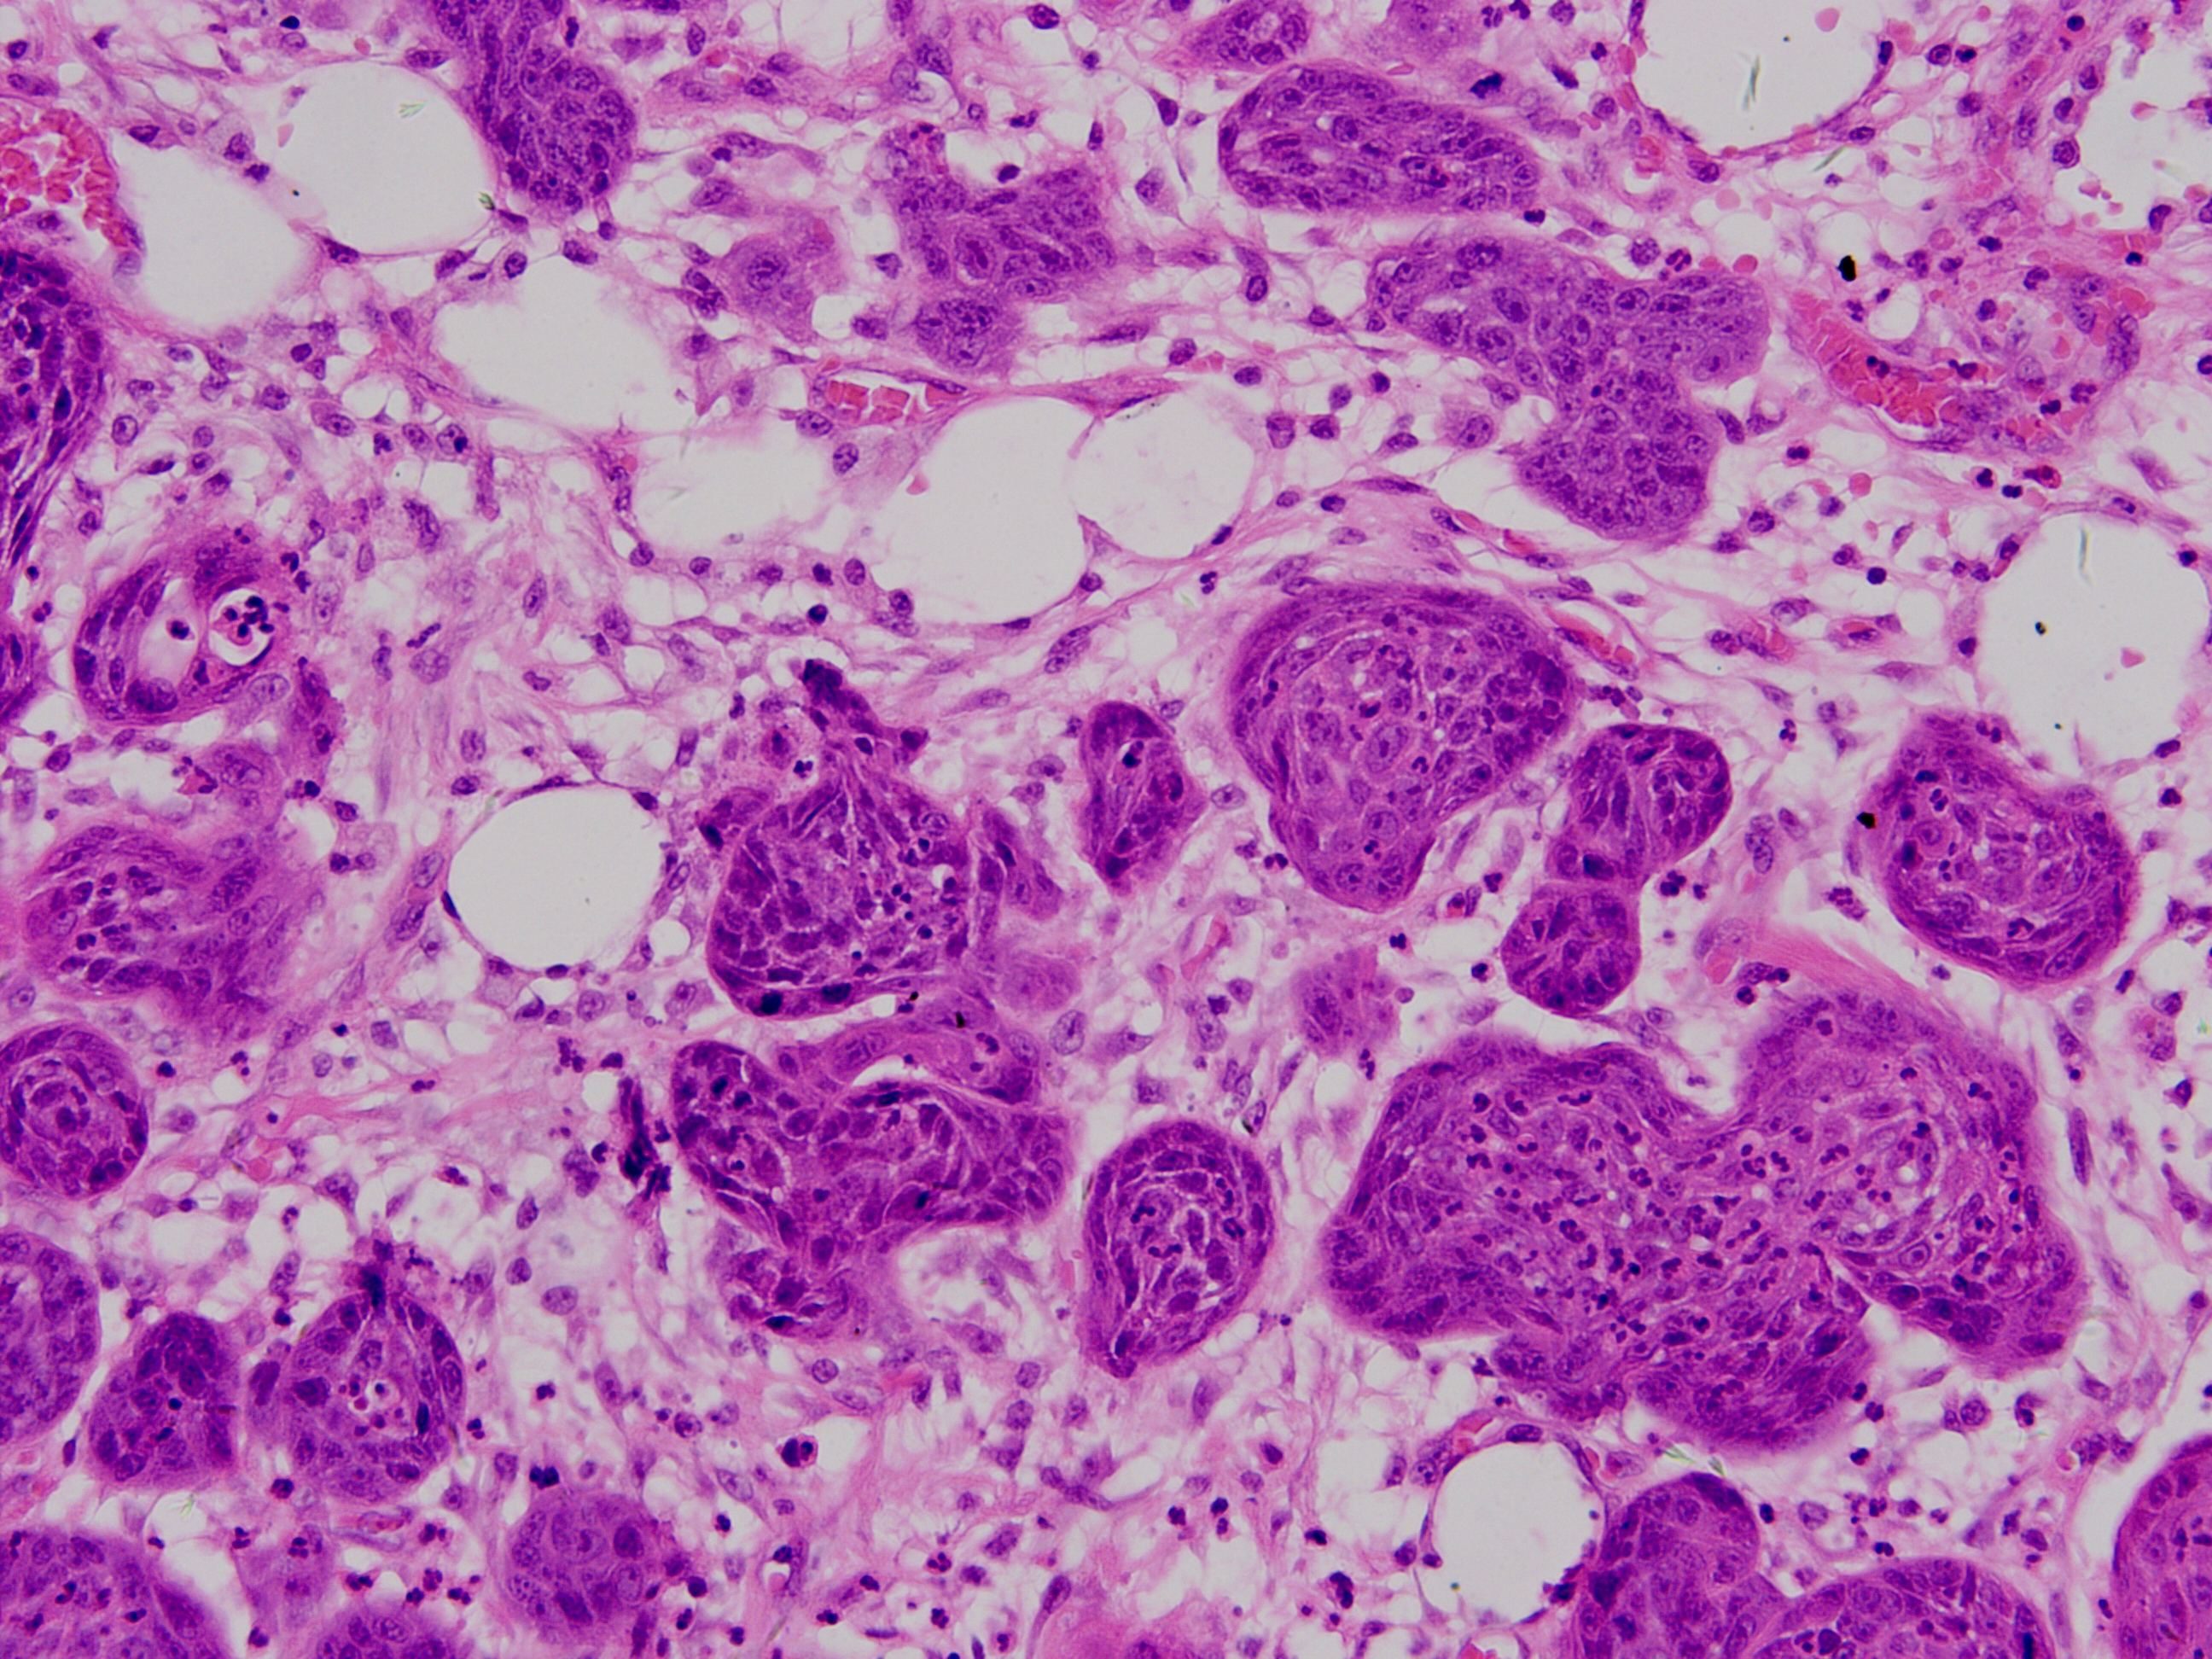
Above: ×200.
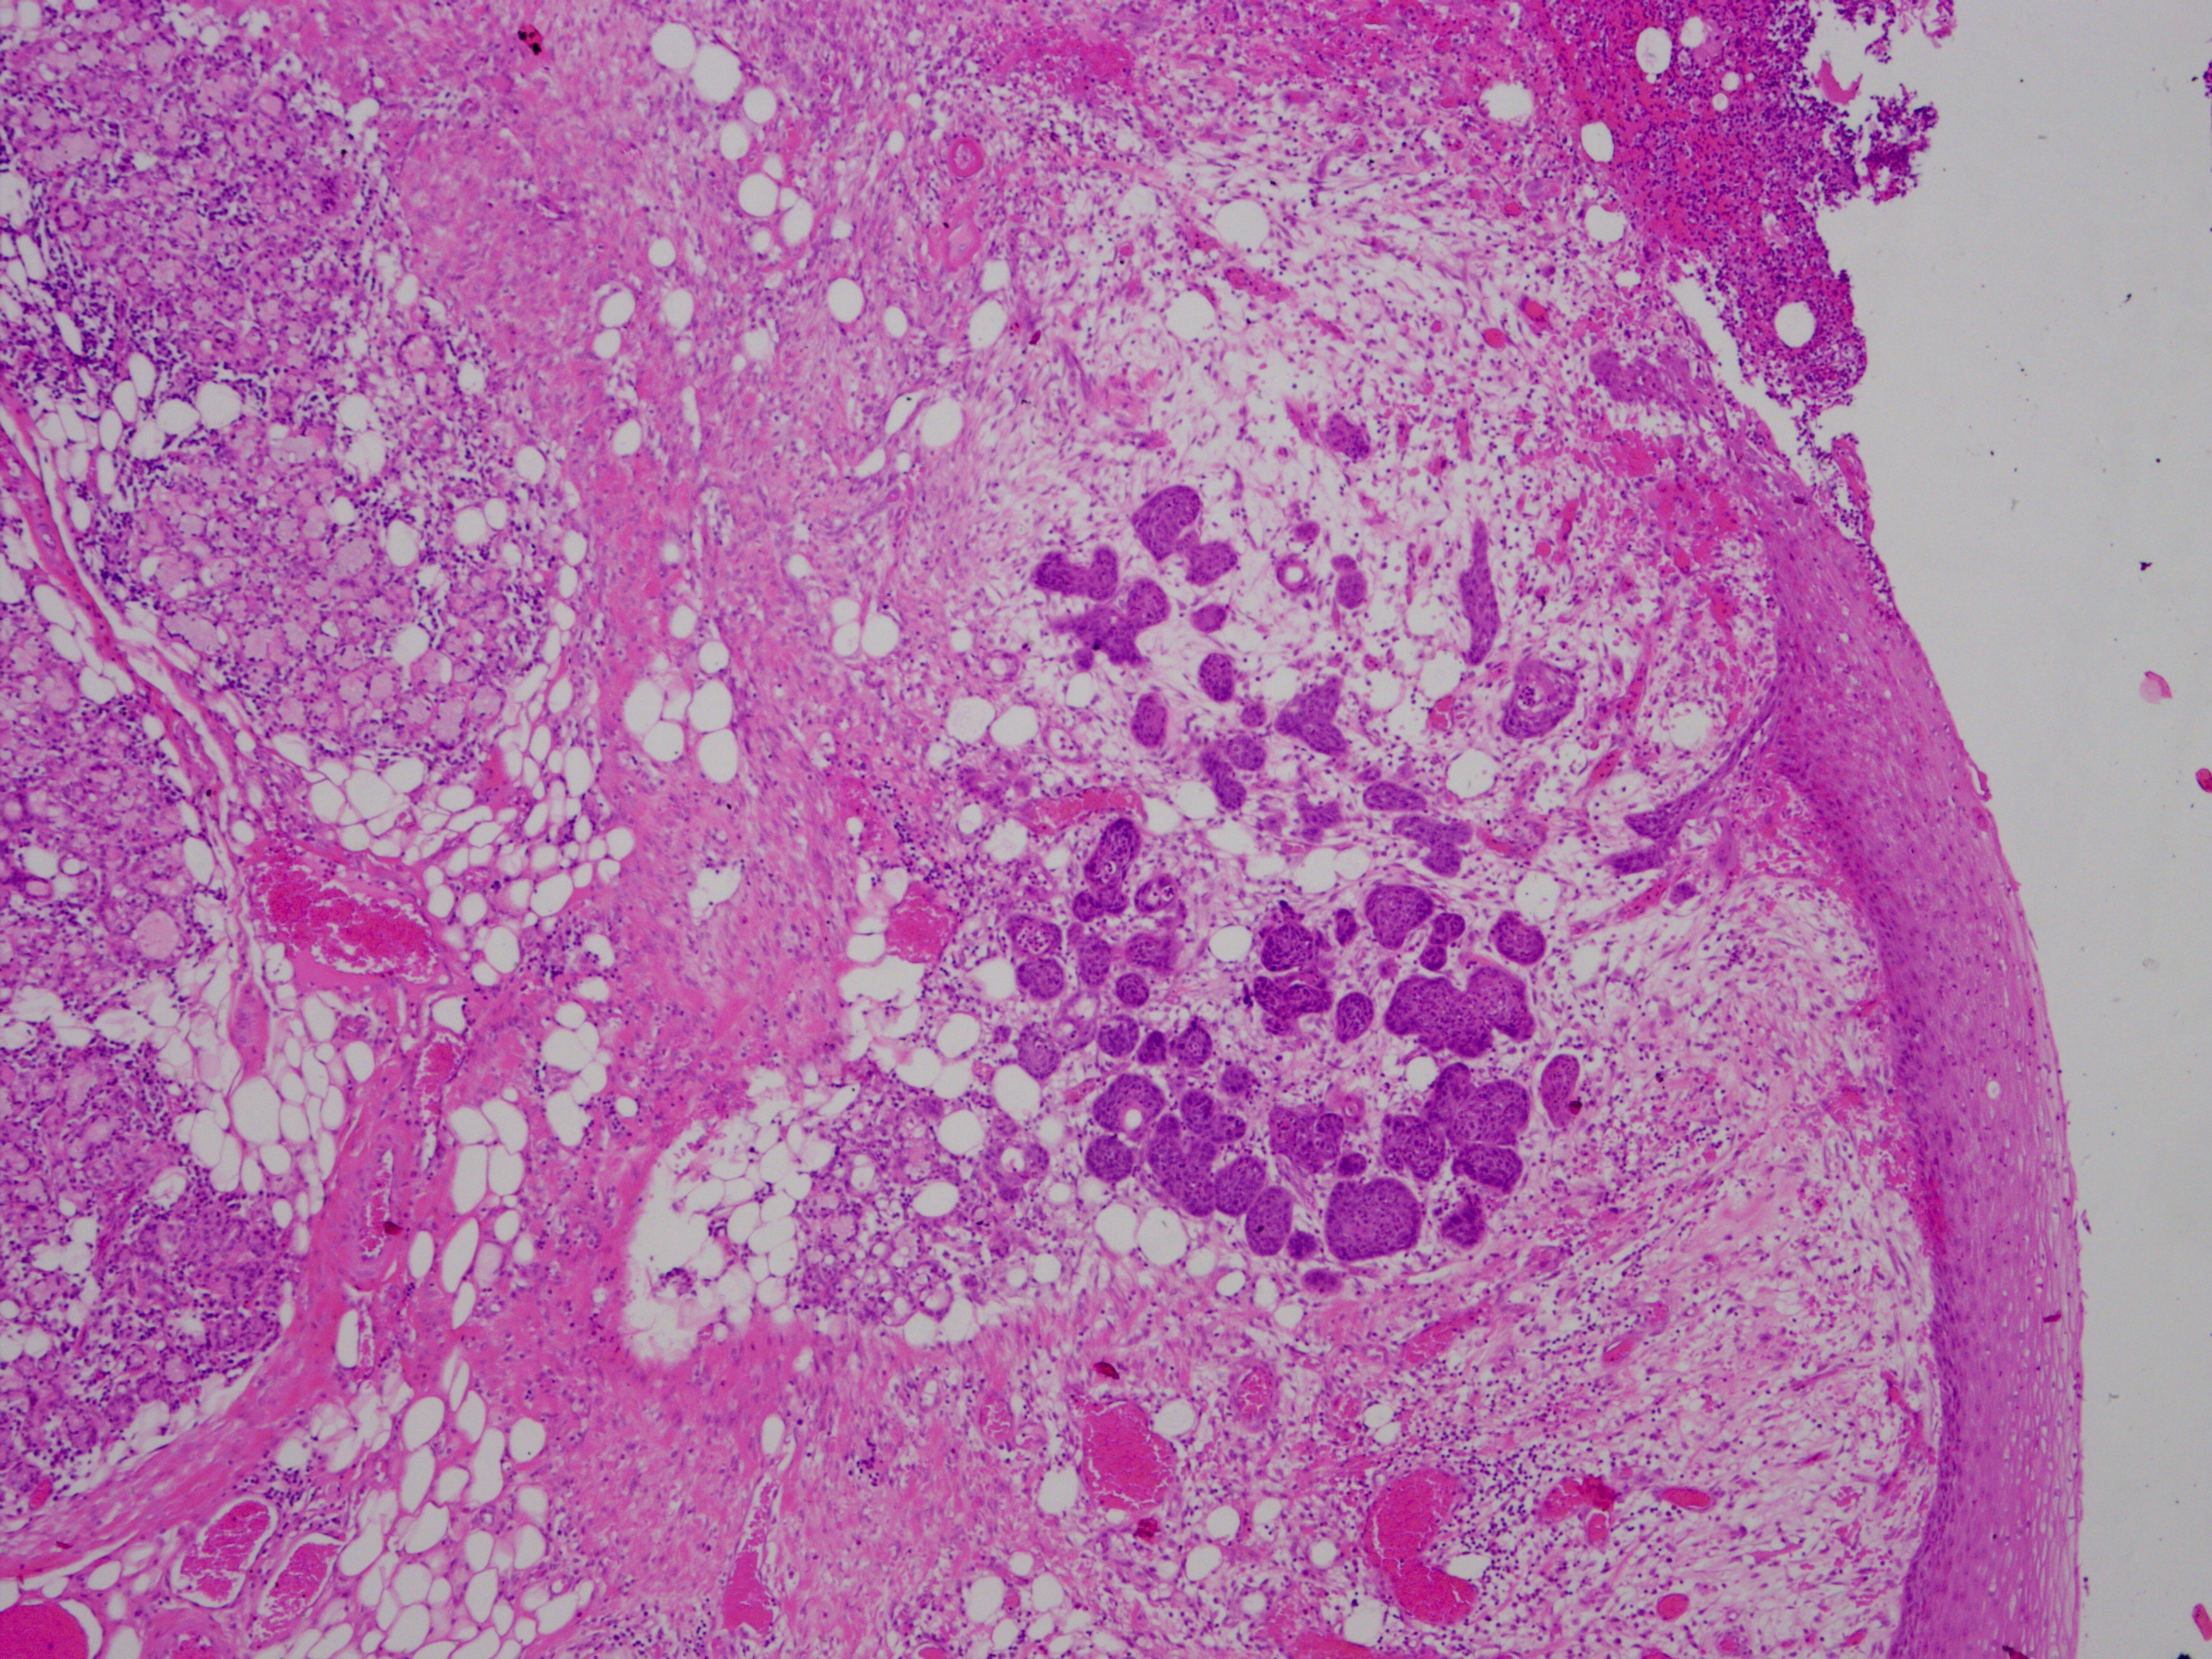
Above: ×40.
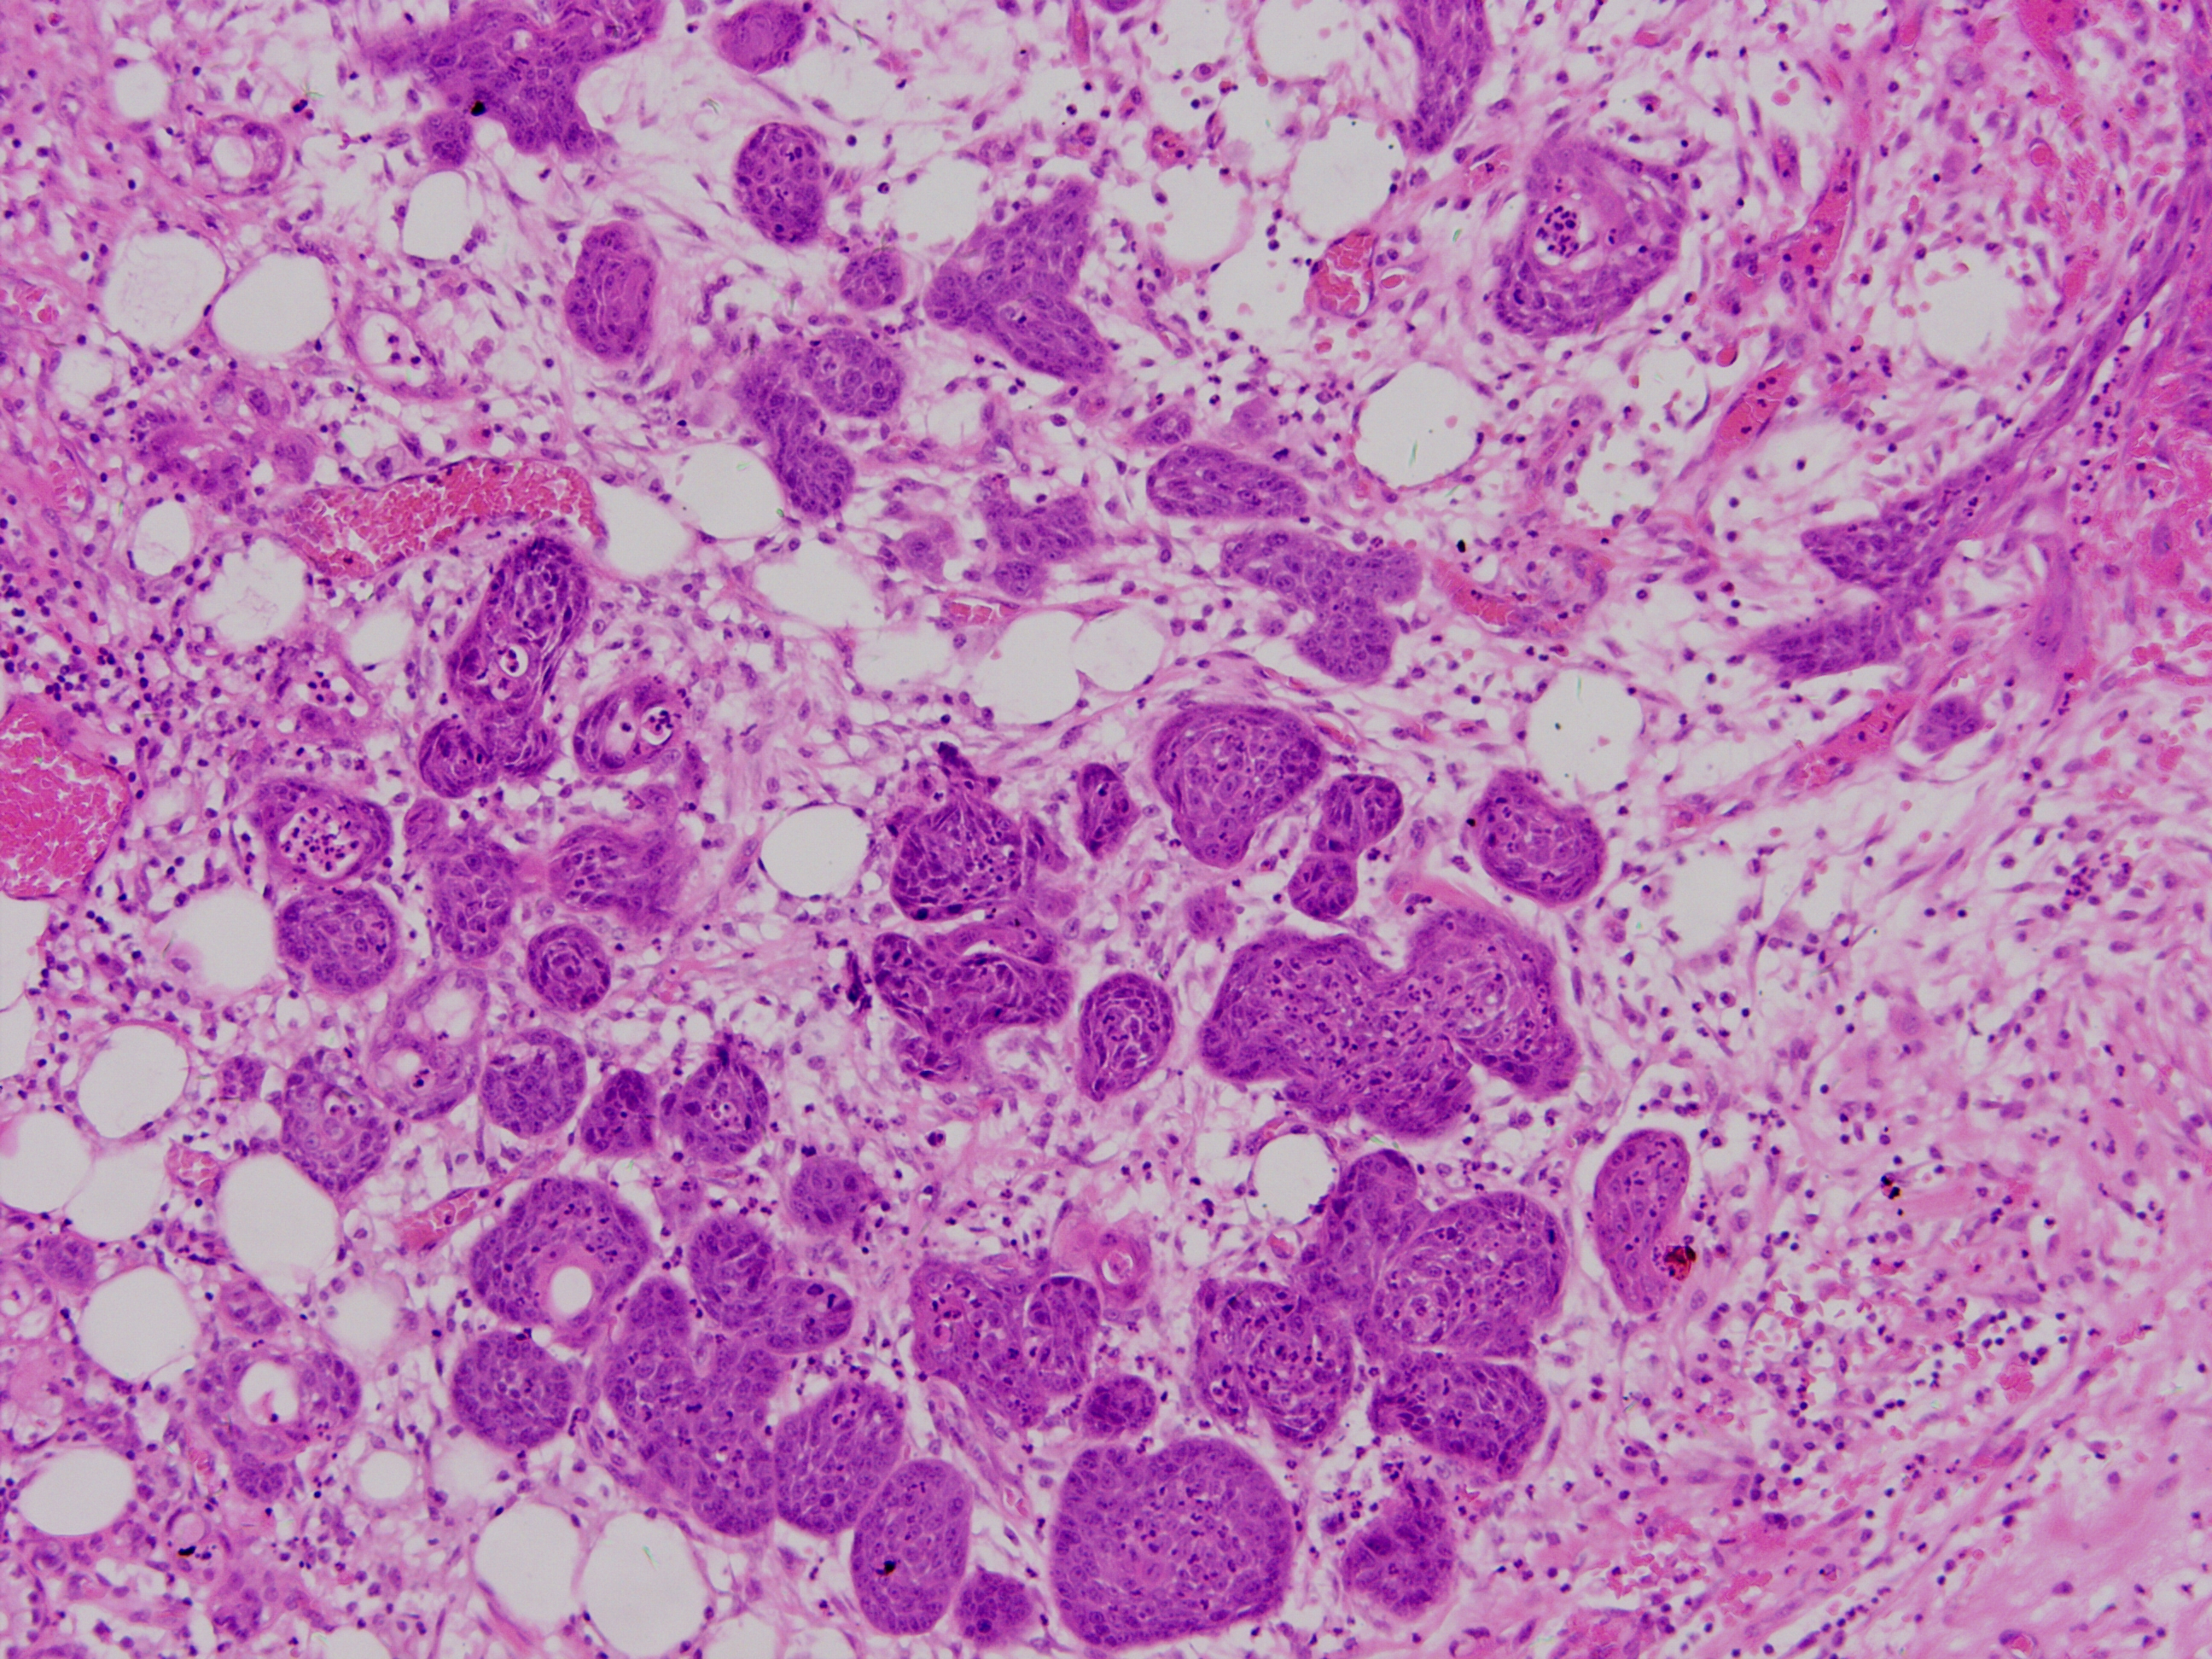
Above: ×100.
Histology of a lesion of the tongue (H&E). The pathologist photographed the tumor.
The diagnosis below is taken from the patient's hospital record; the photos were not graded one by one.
The diagnosis is moderately differentiated squamous cell carcinoma (G2).